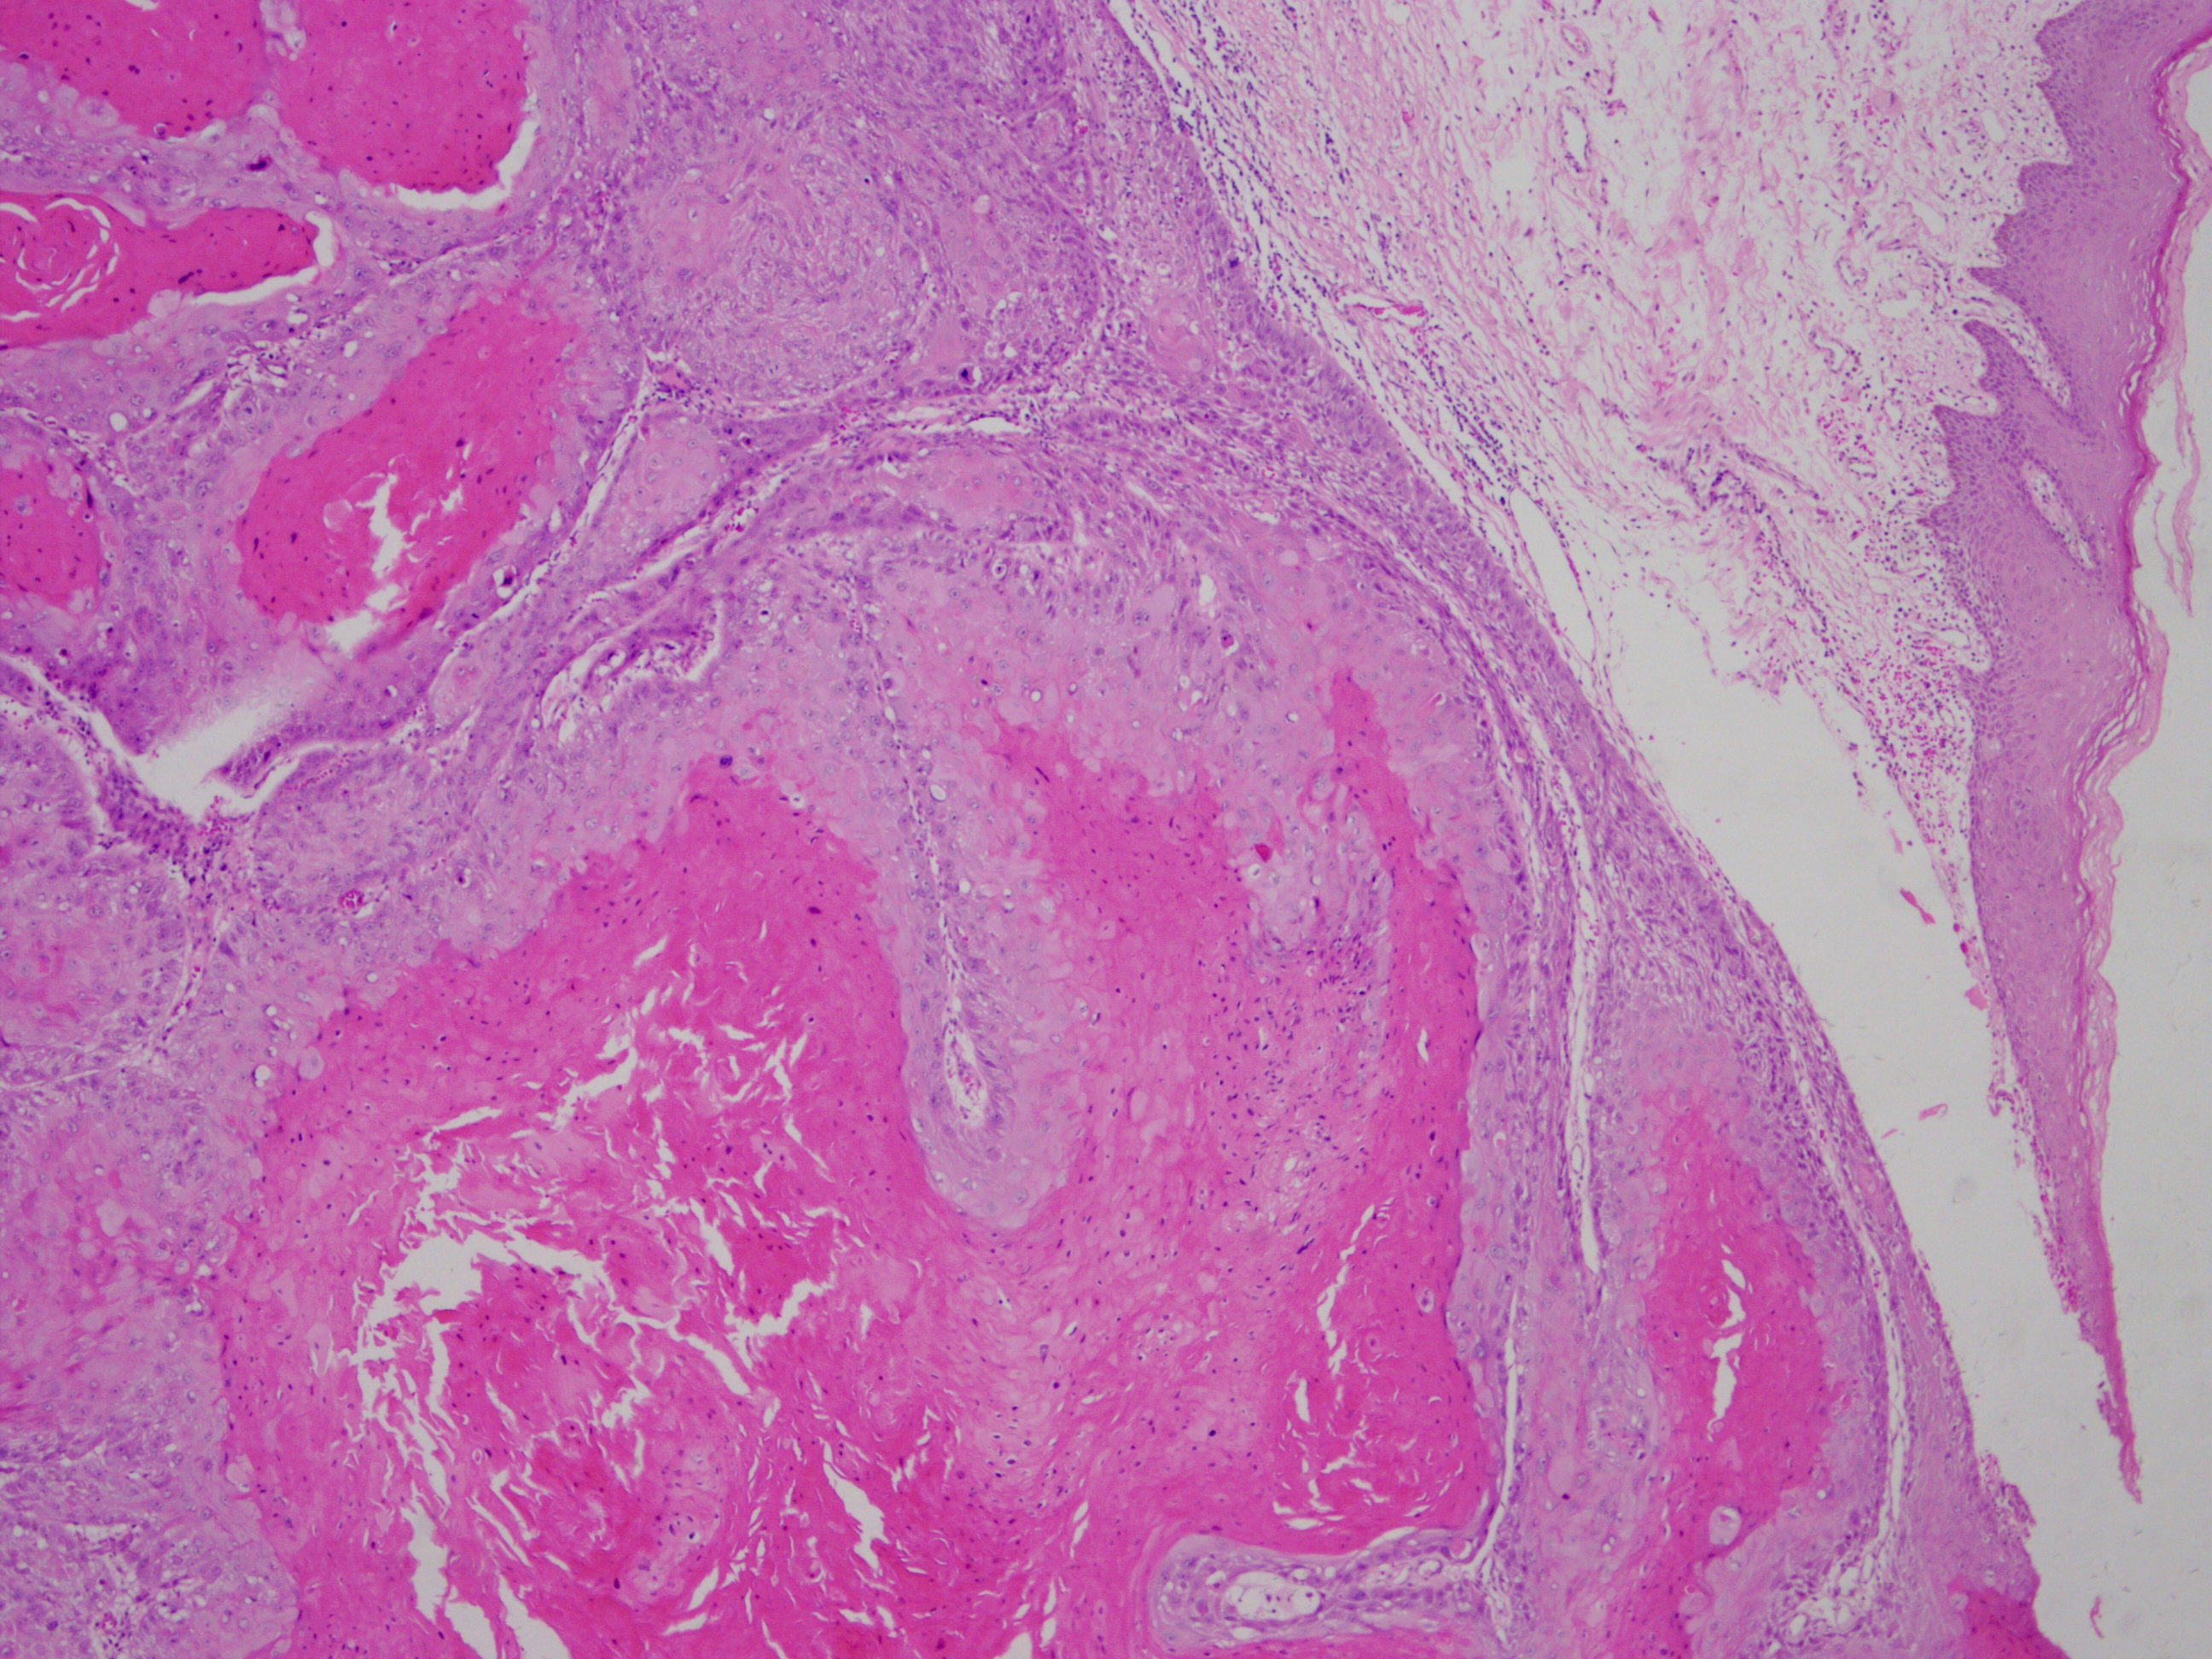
Figure 1. H&E, total magnification 40×.
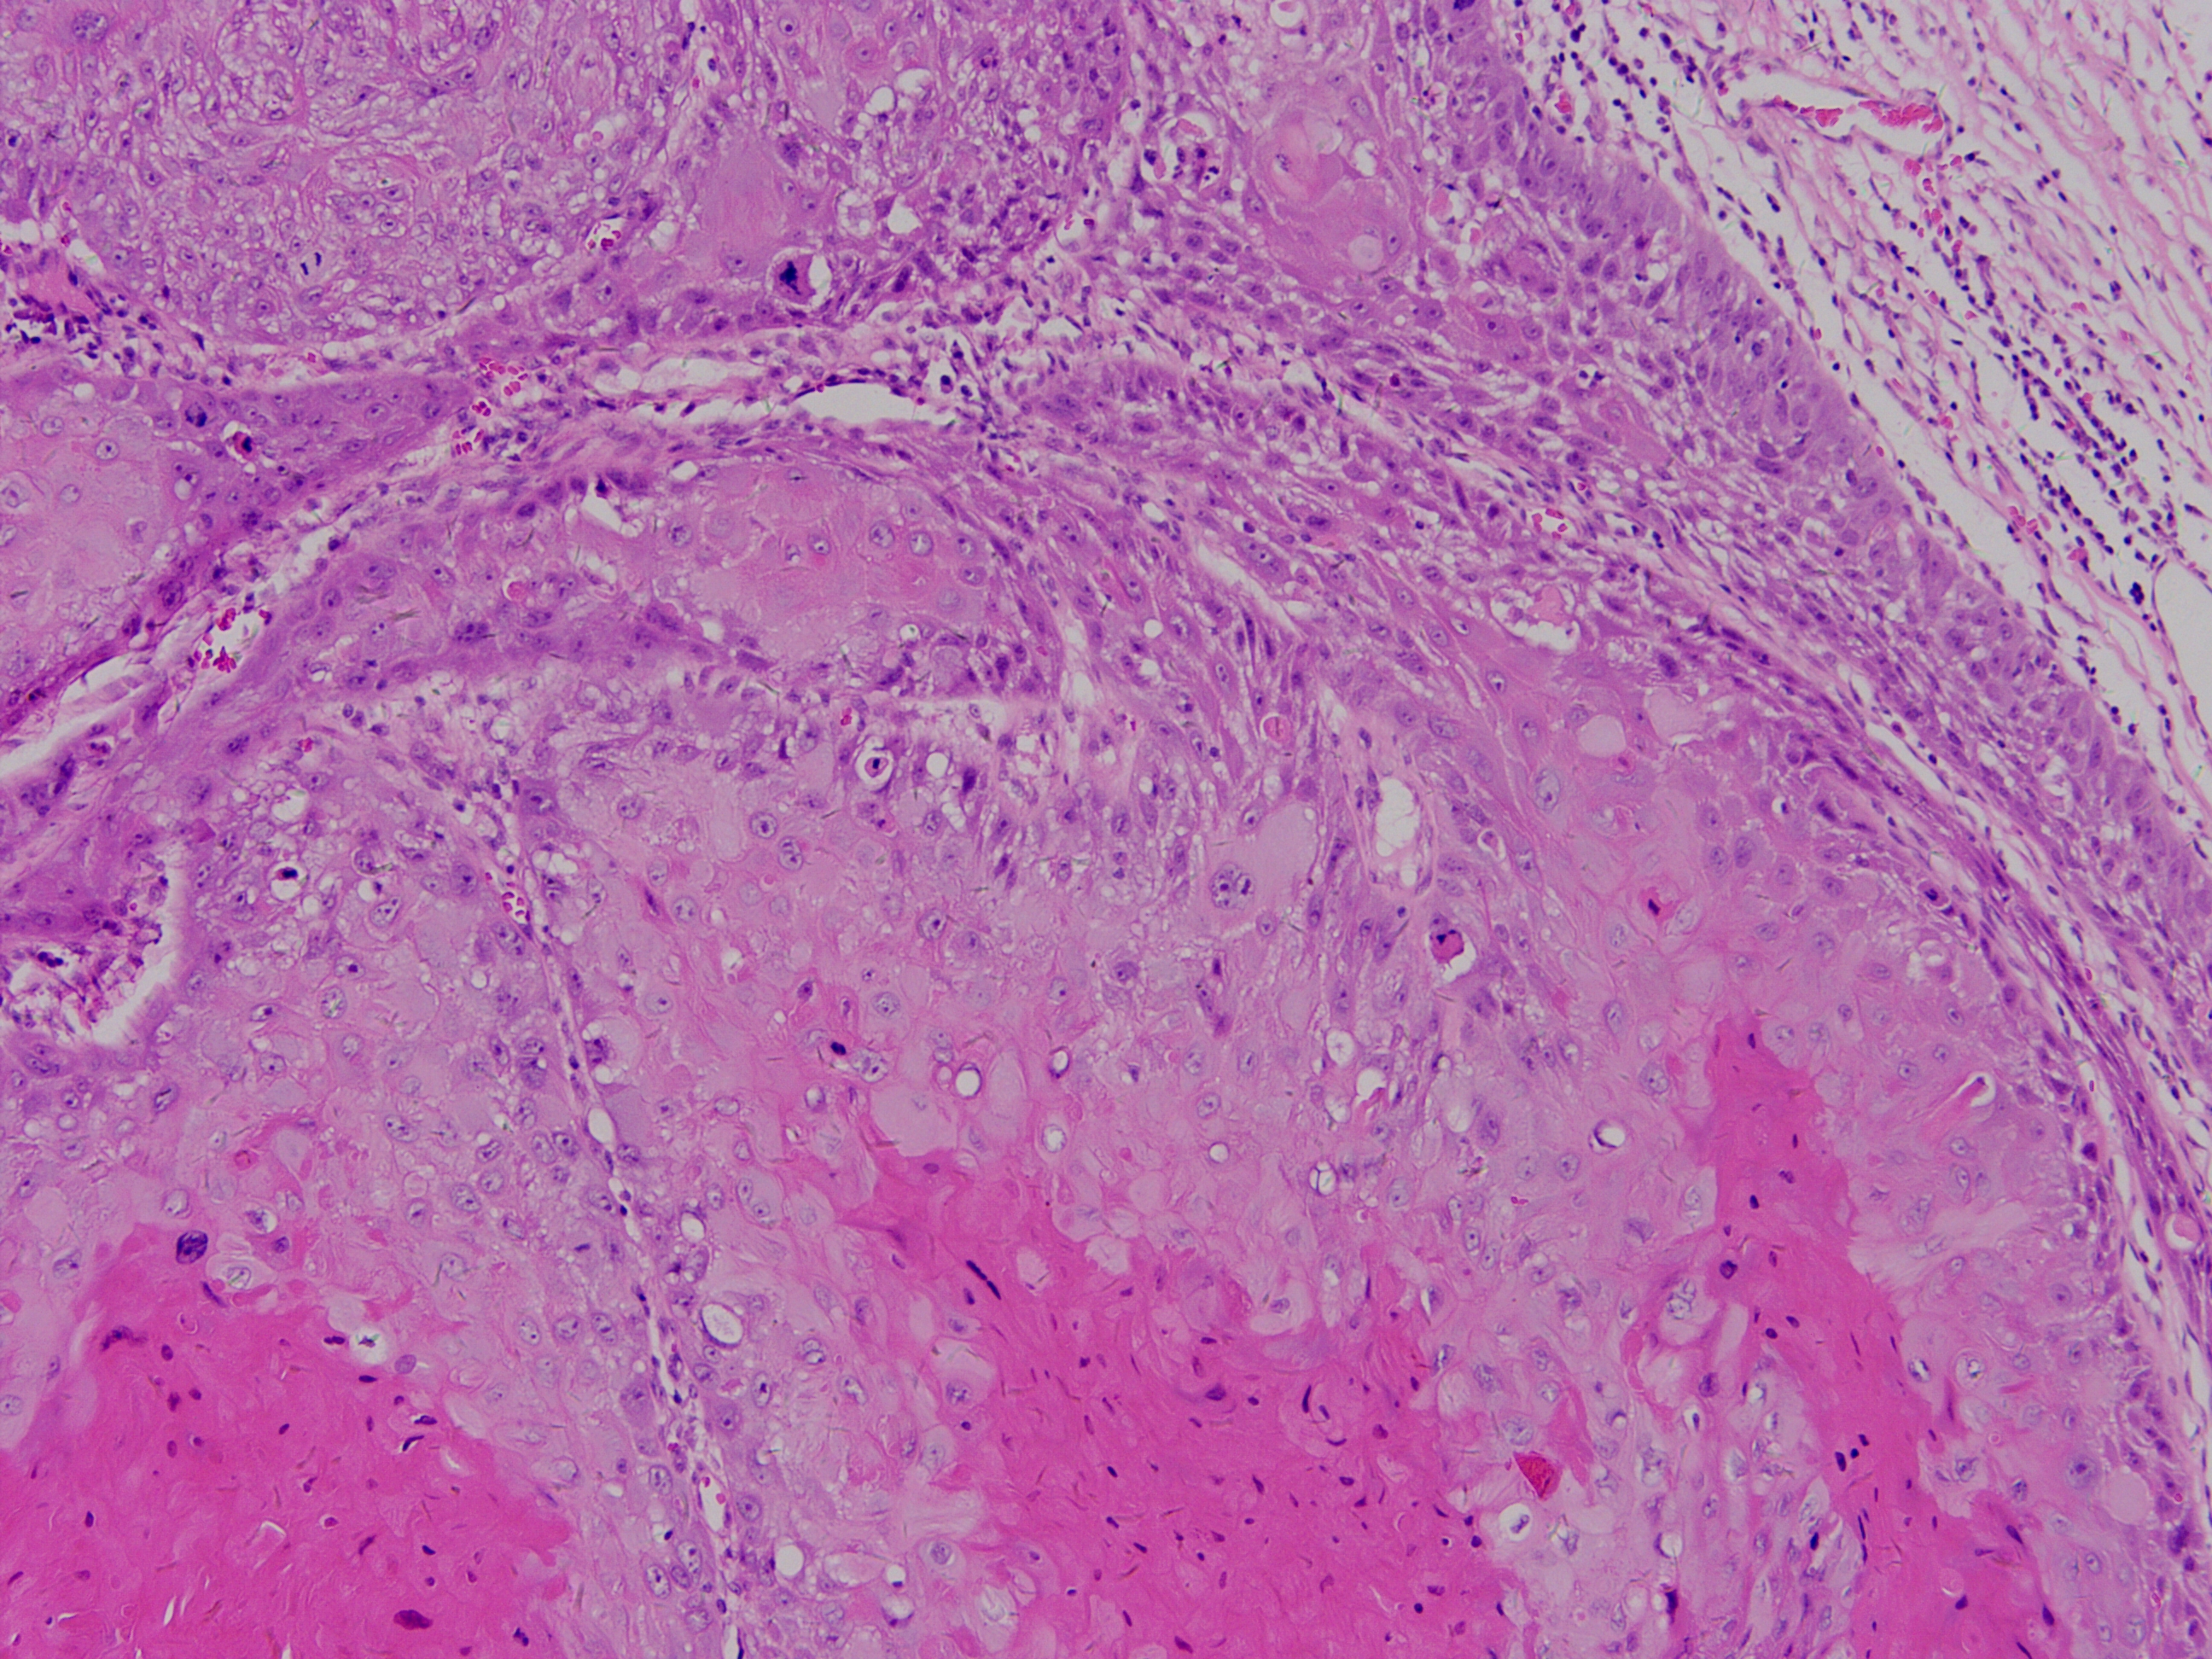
Figure 2. H&E, total magnification 100×.
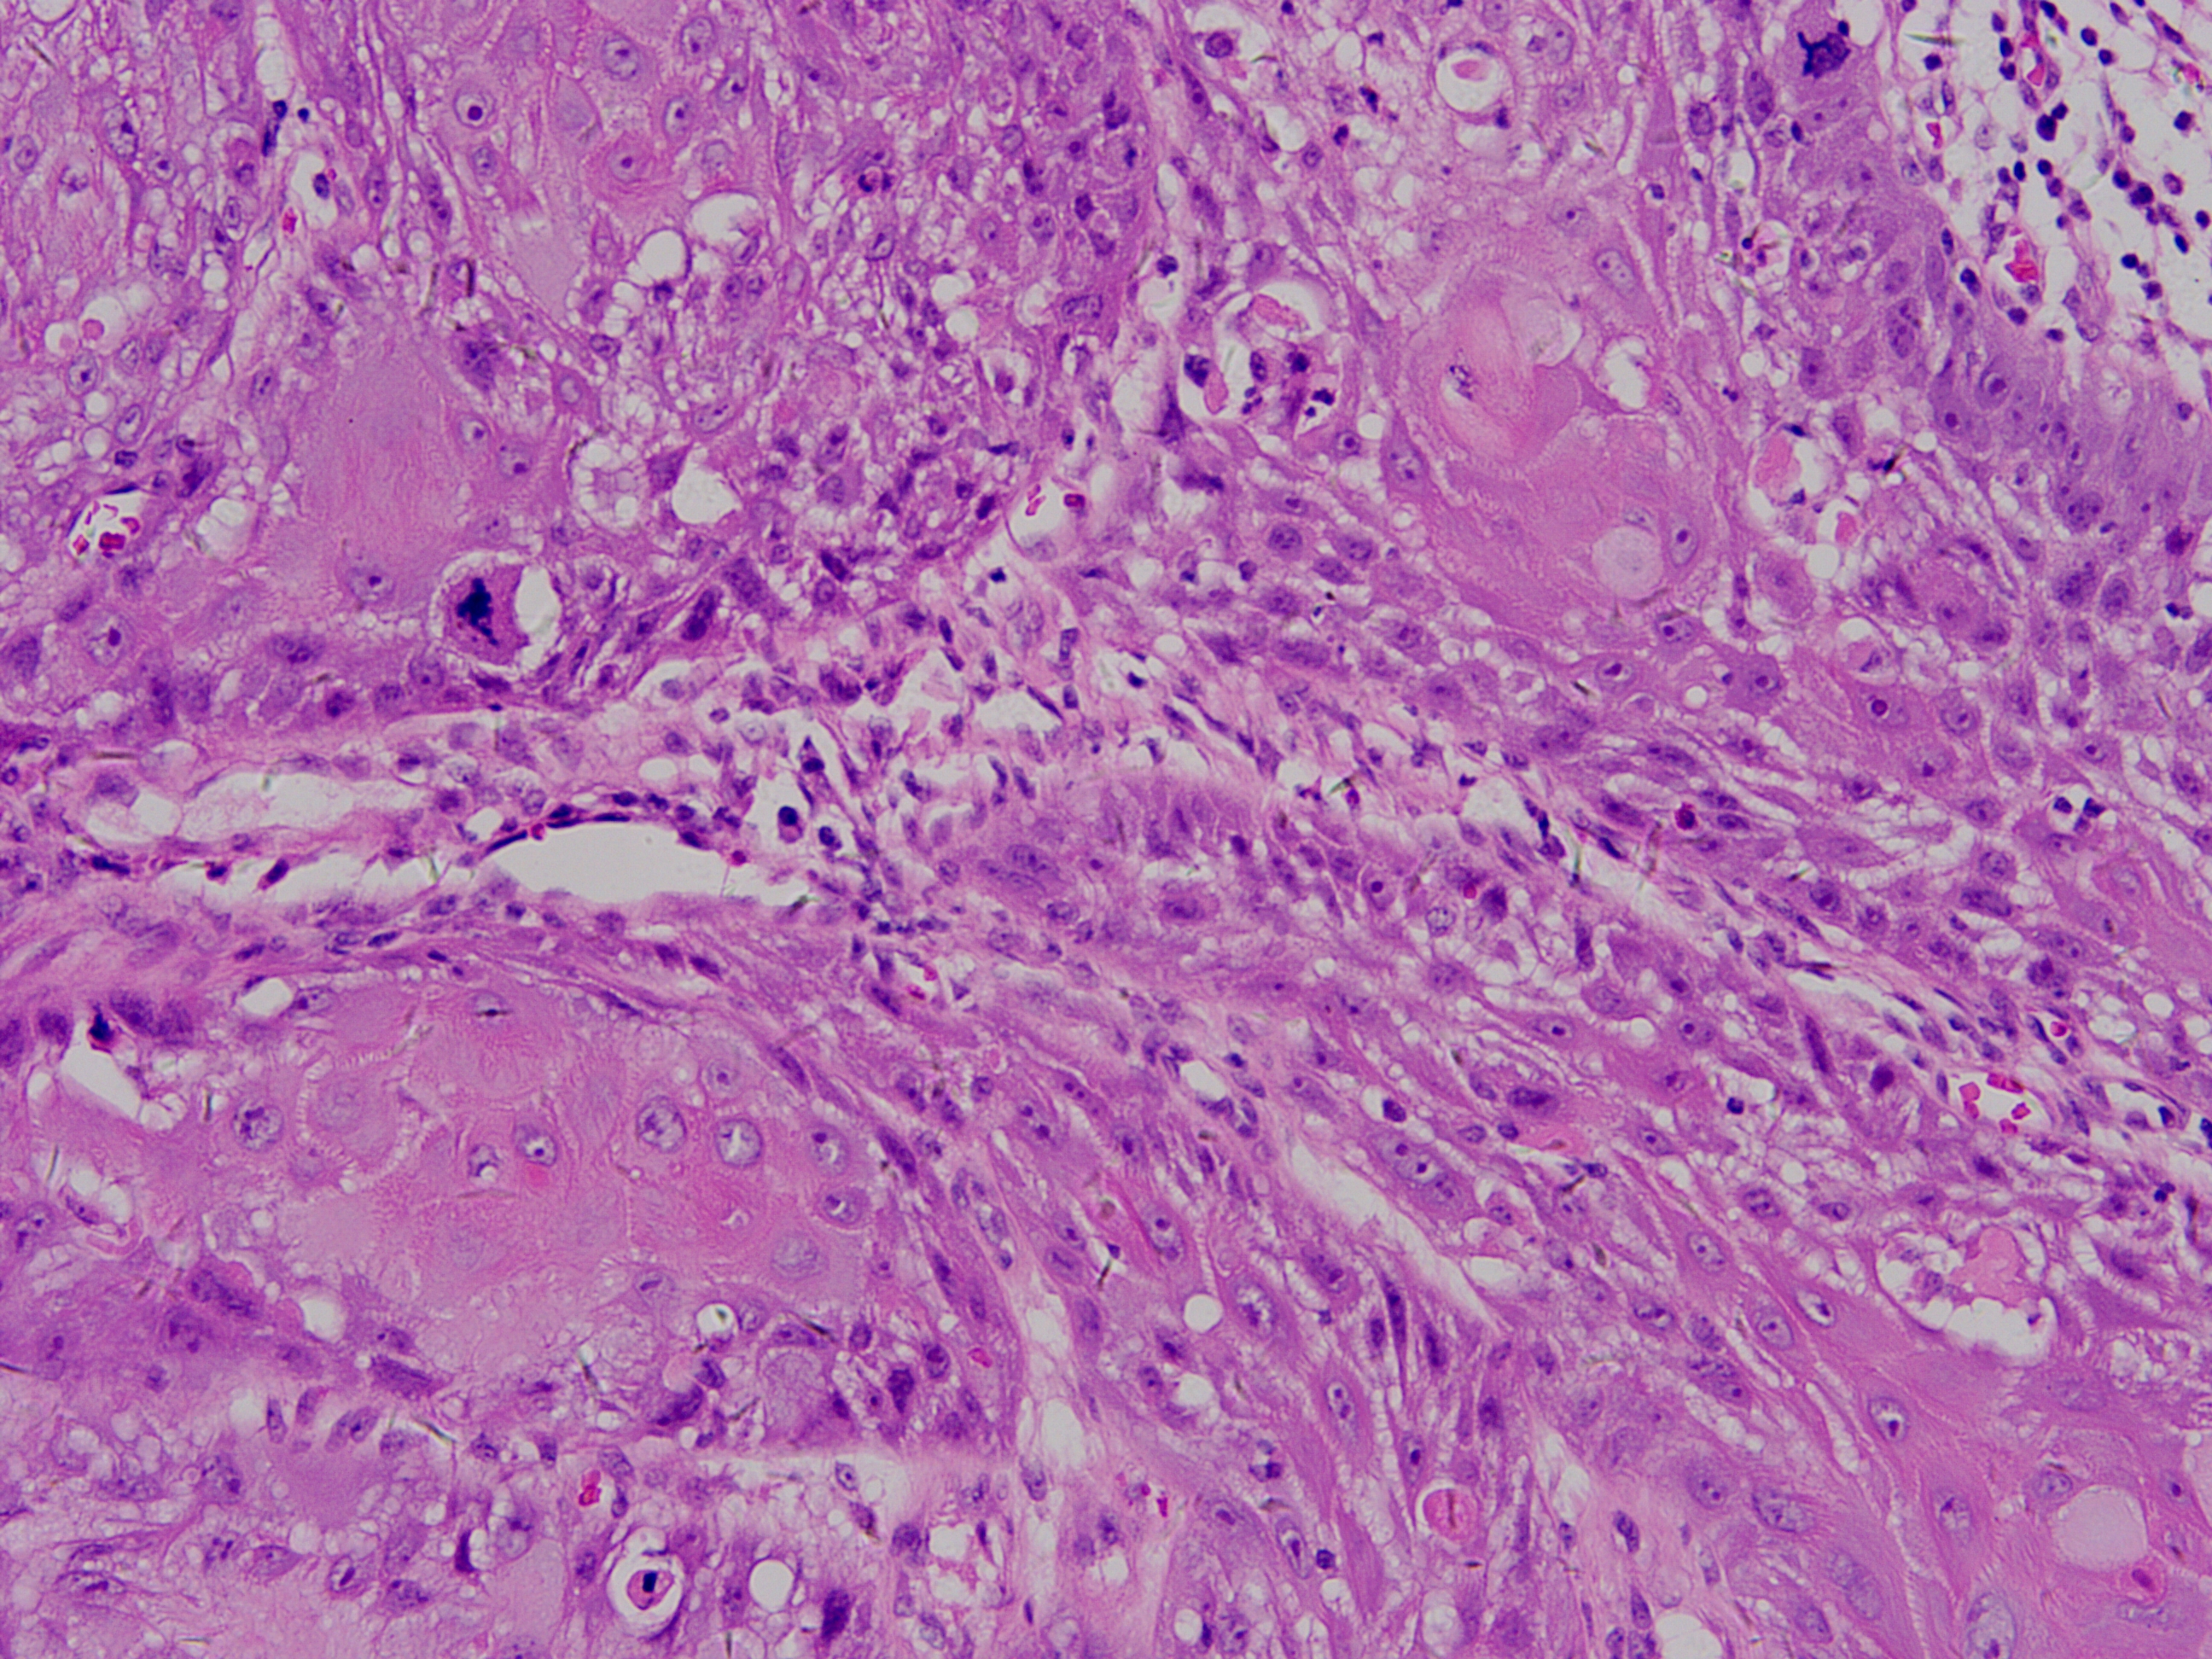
Figure 3. H&E, total magnification 200×.
Formalin-fixed, paraffin-embedded tissue from the gingiva or jaw, stained with H&E; three views of one area from the lesion.
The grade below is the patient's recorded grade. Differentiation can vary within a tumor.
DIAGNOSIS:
Moderately differentiated squamous cell carcinoma of the gingiva or jaw.